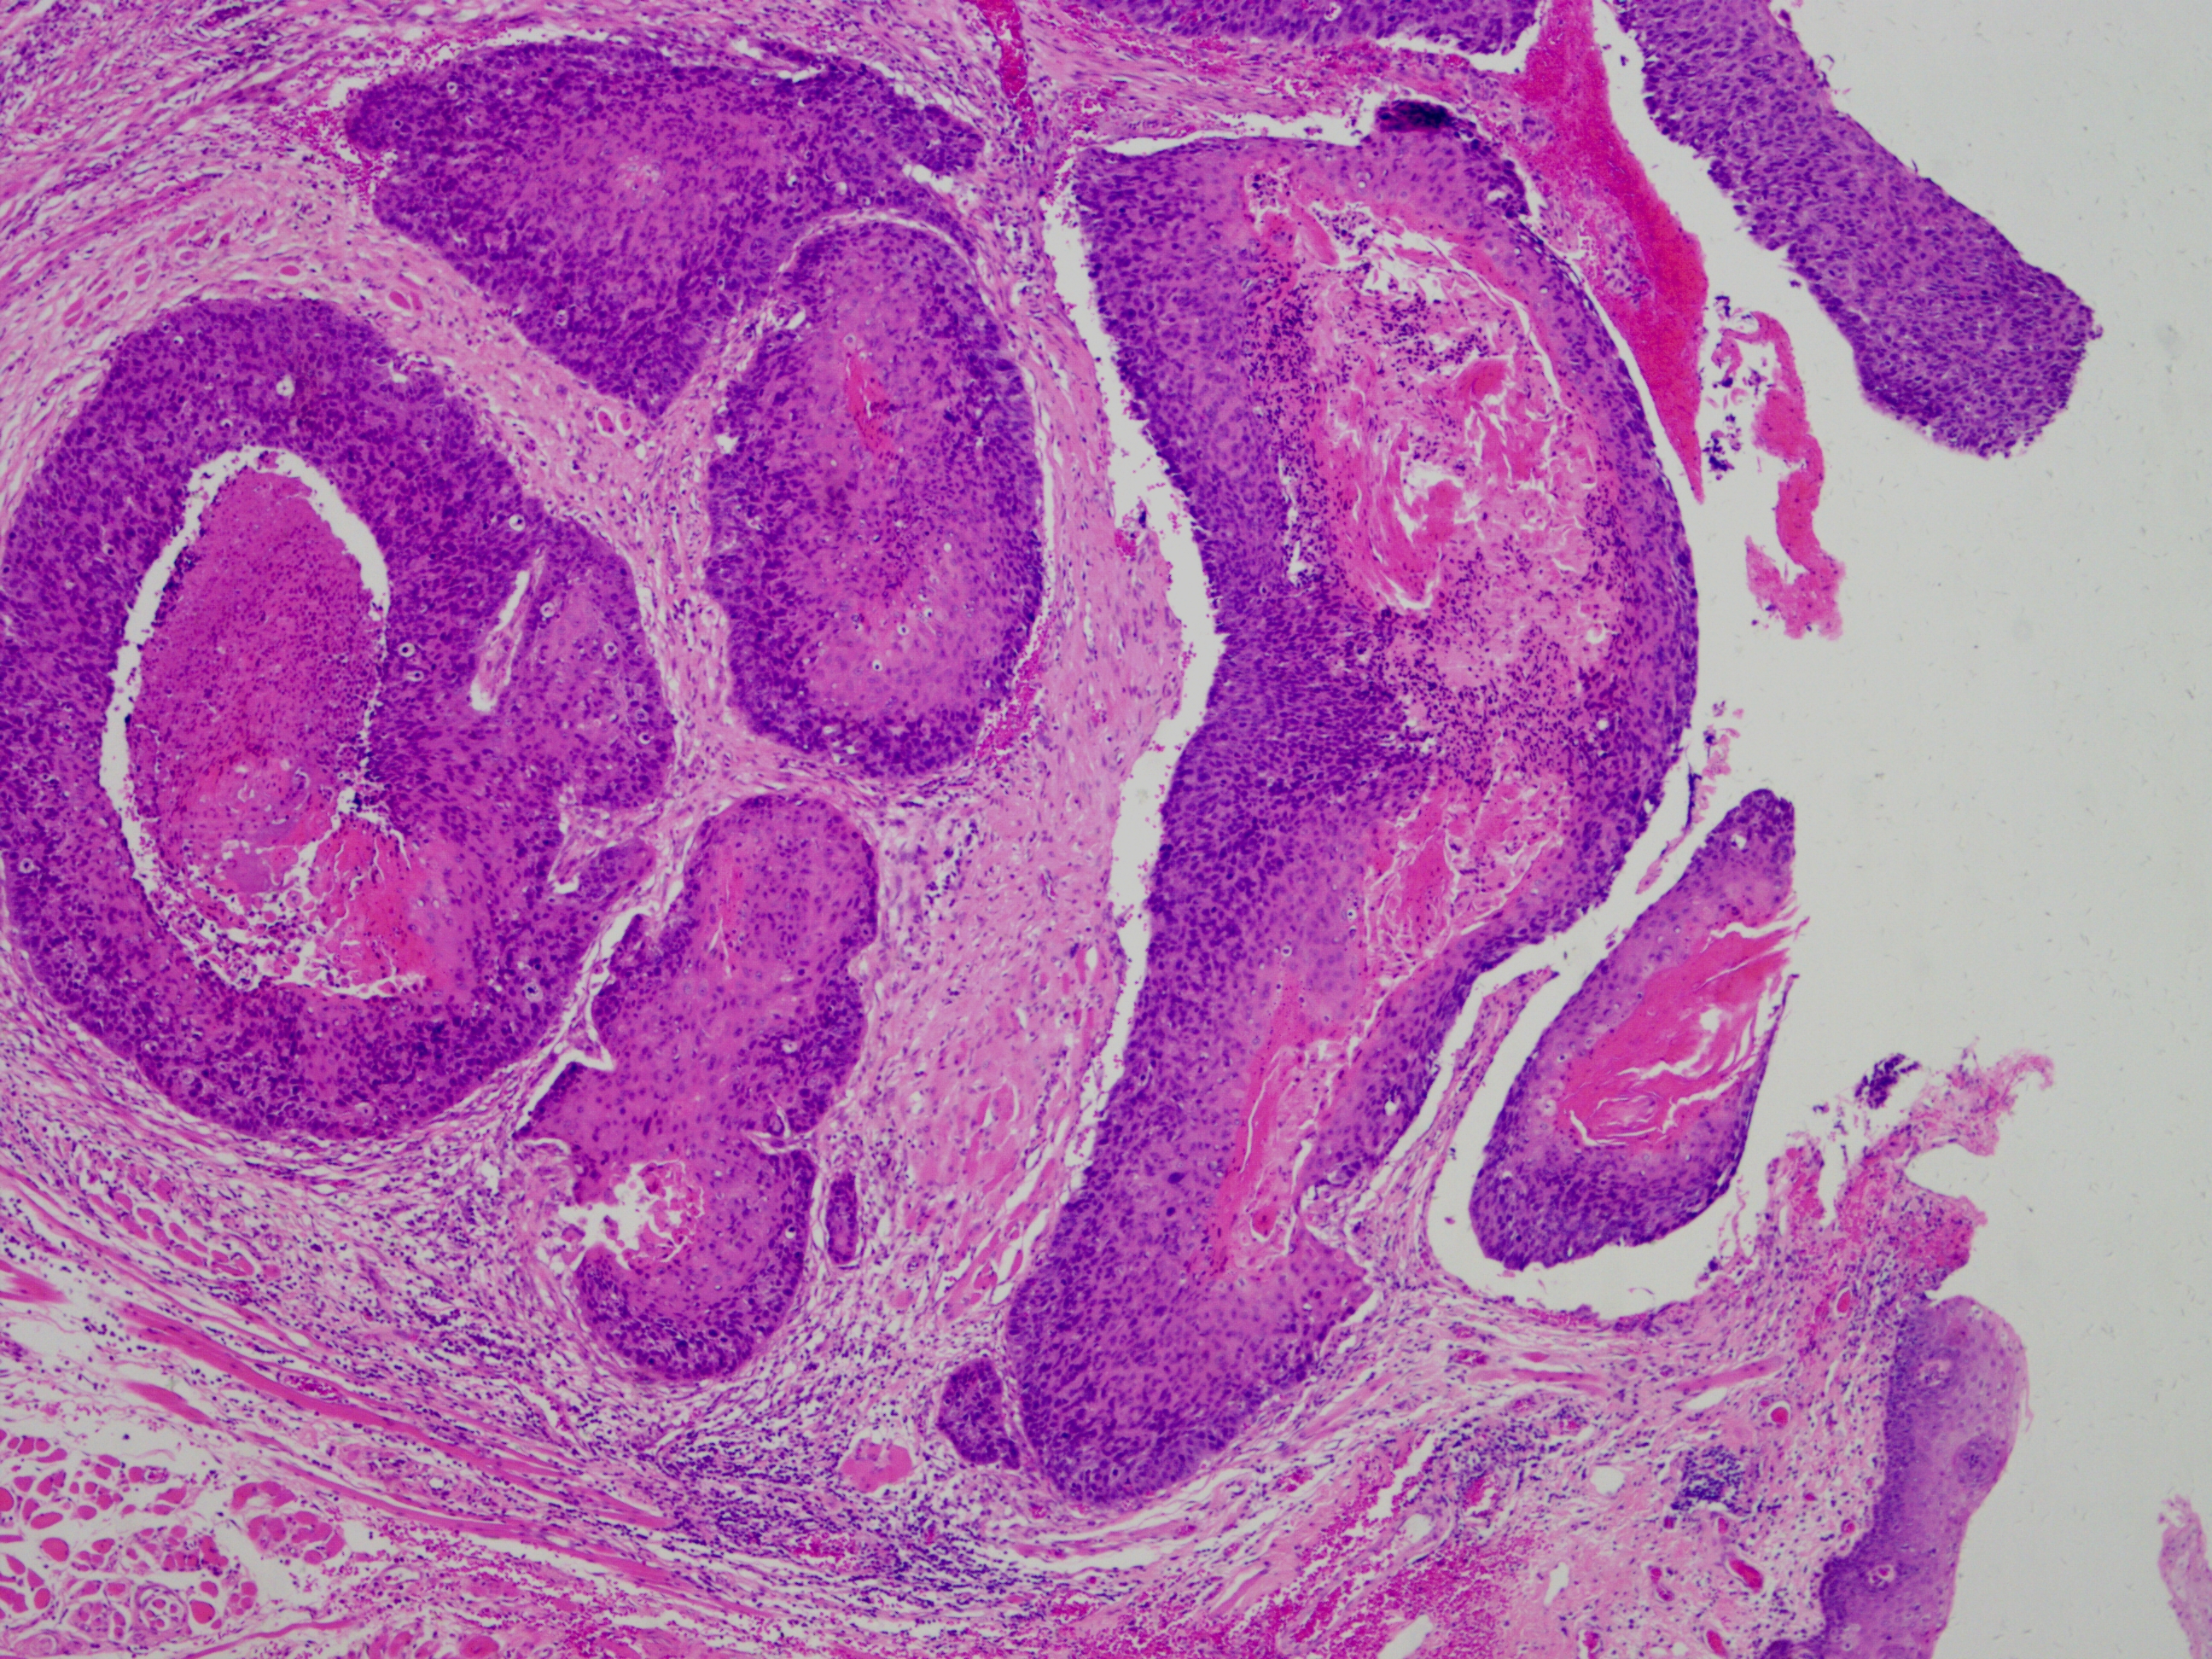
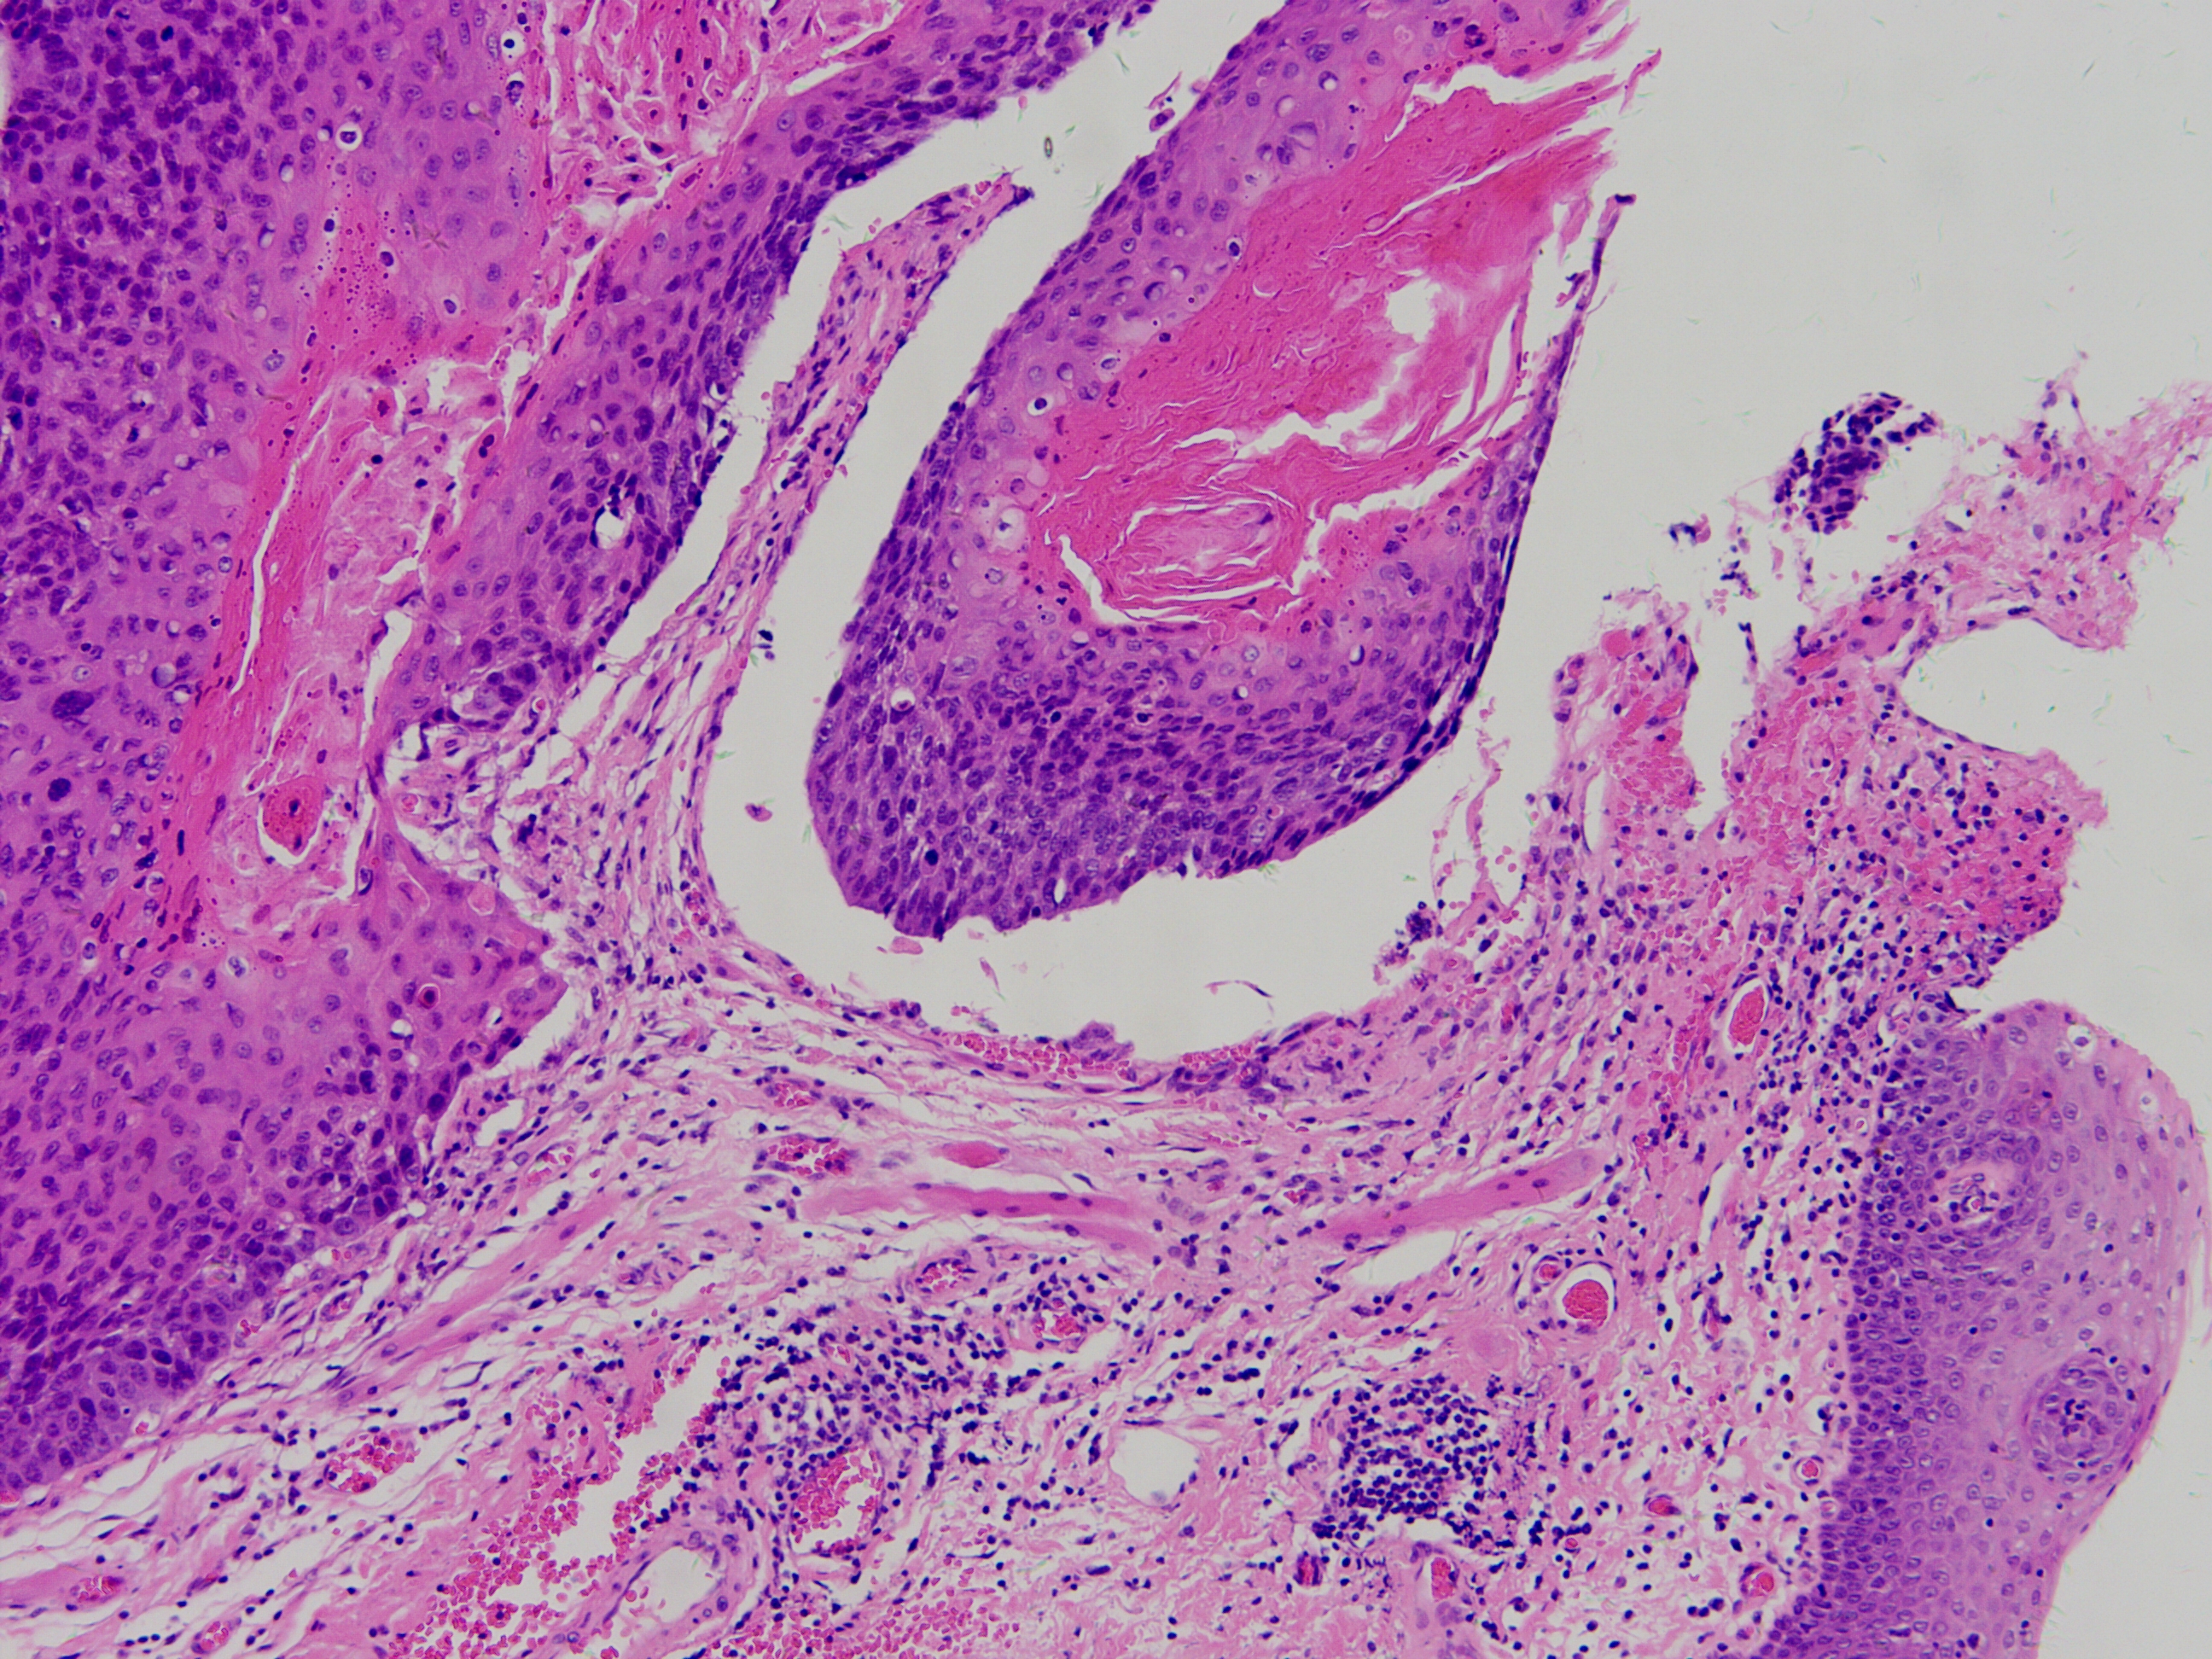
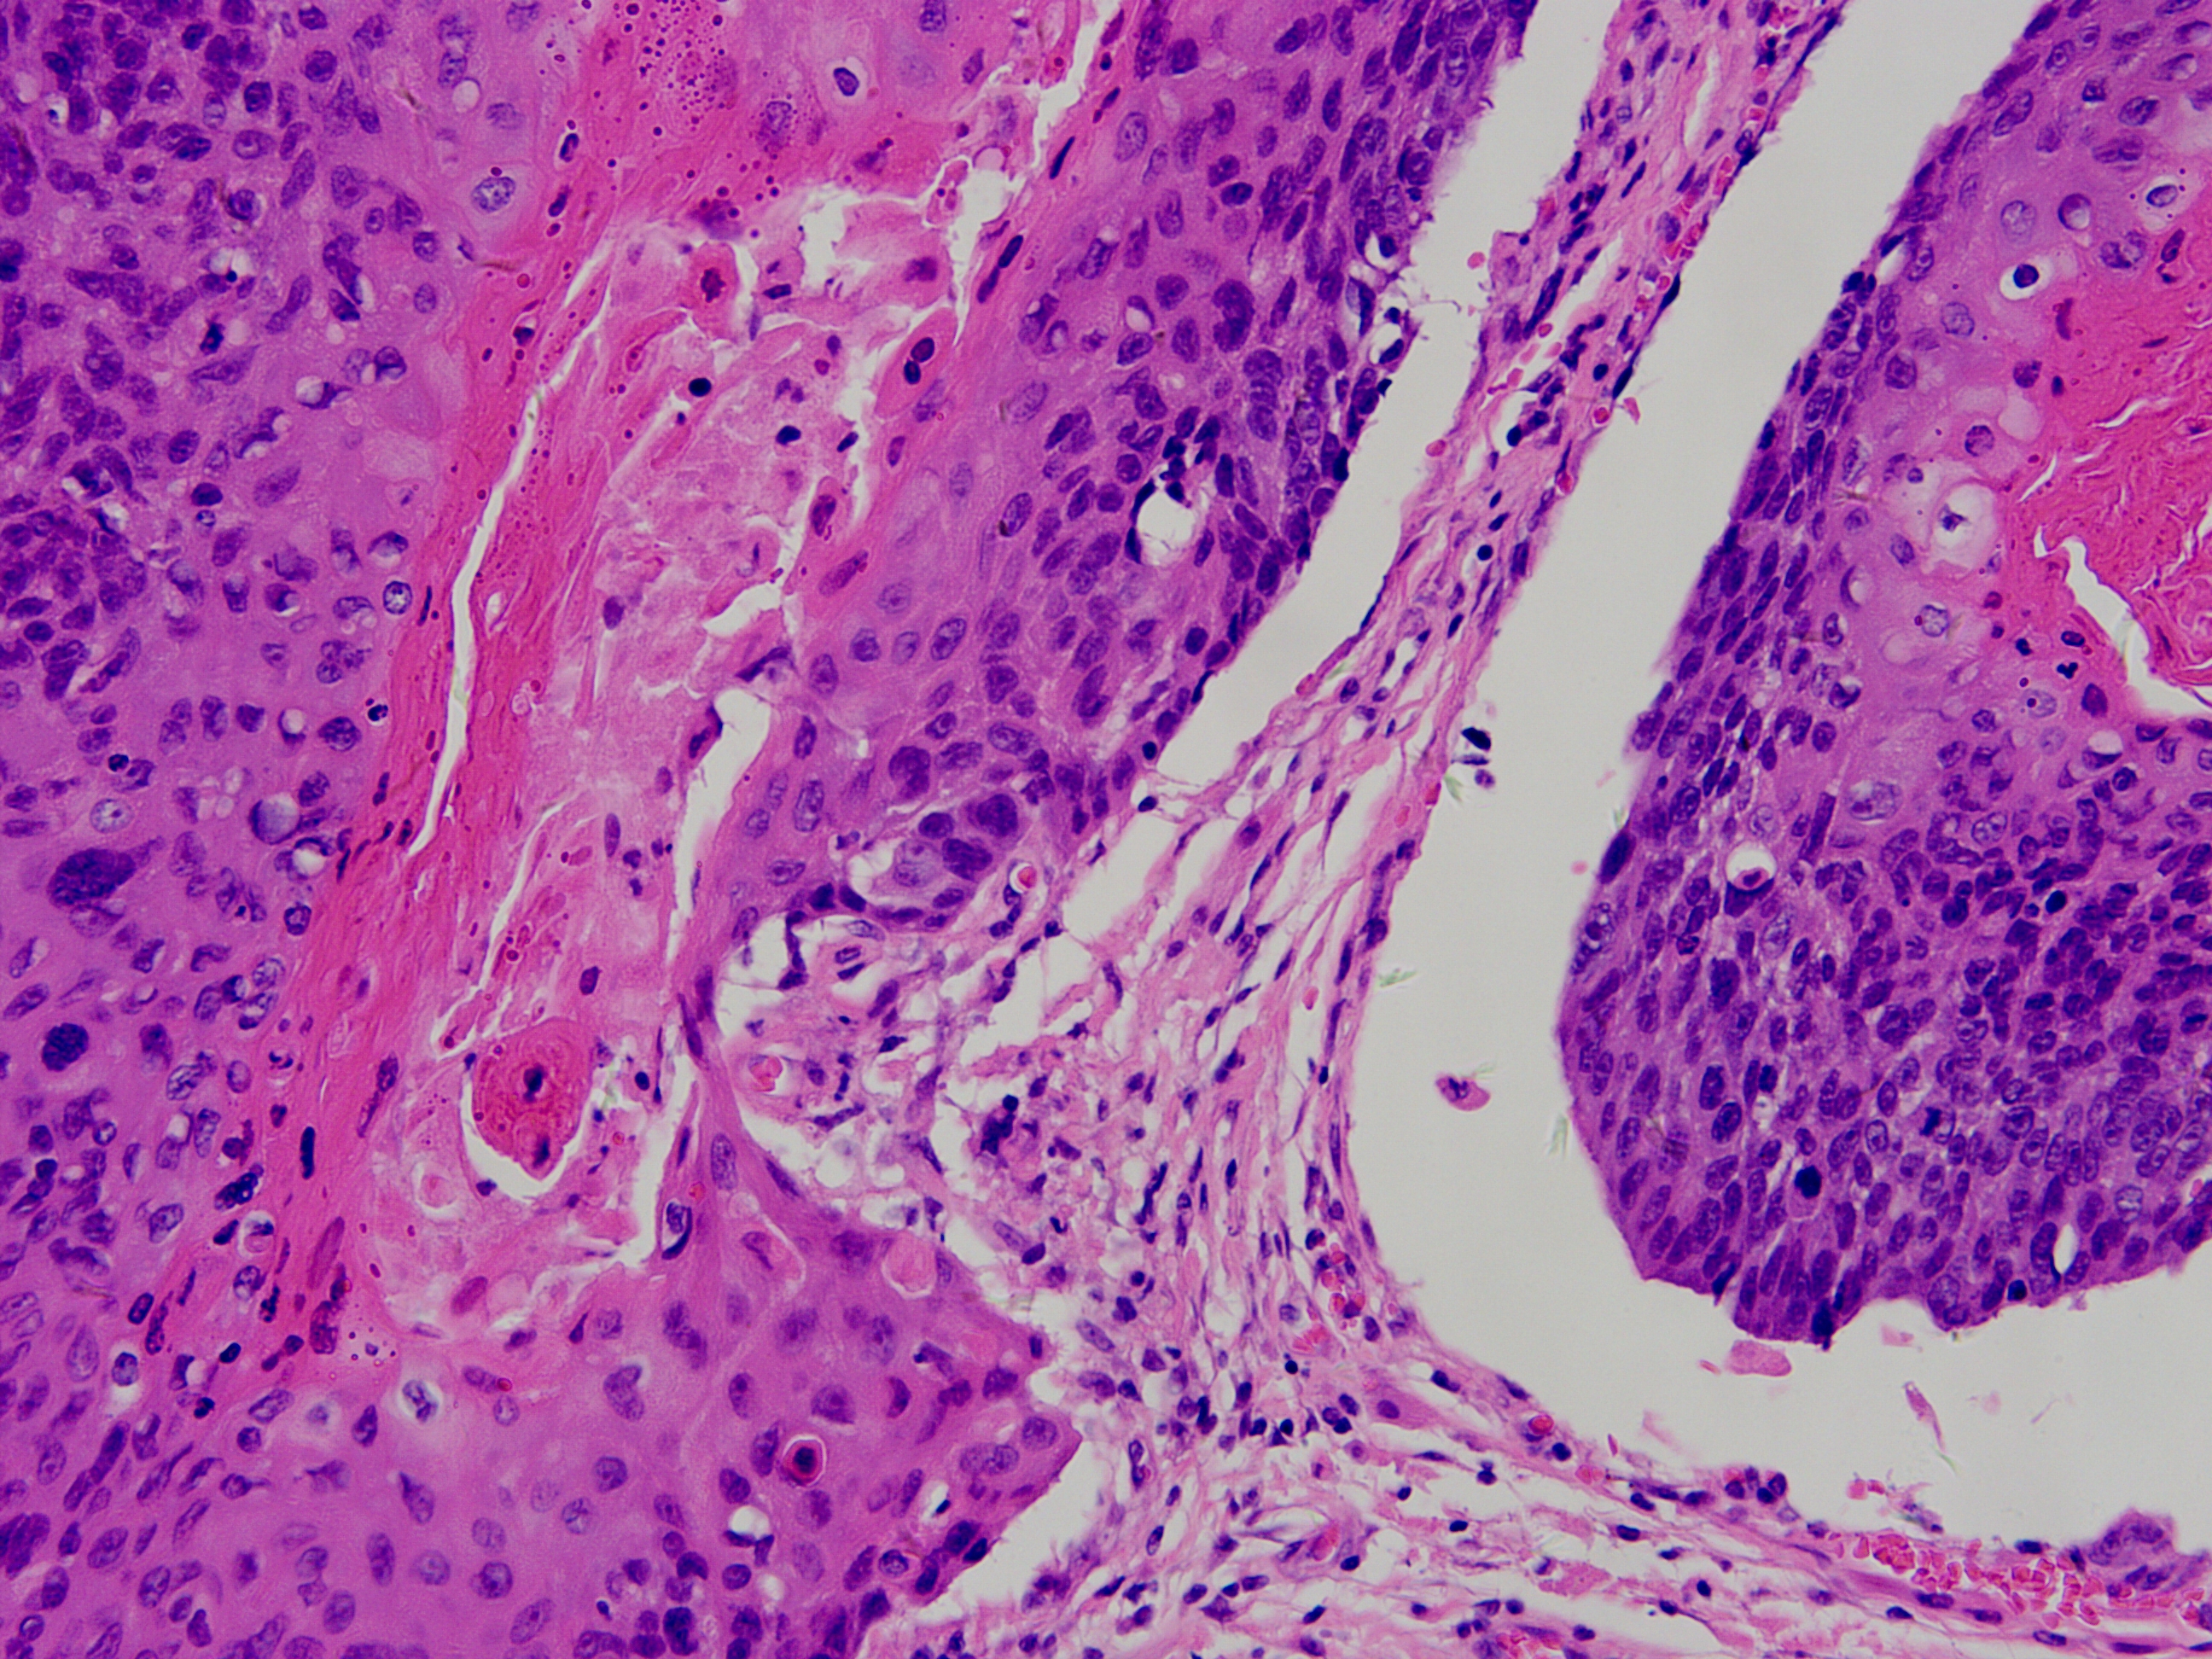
Three microscope photos at total magnifications of 40×, 100× and 200×, in that order: a lesion removed from the floor of the mouth, stained with H&E, showing the tumor.
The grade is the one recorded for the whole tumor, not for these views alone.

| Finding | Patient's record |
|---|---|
| Diagnosis | squamous cell carcinoma |
| Histologic grade | moderately differentiated |